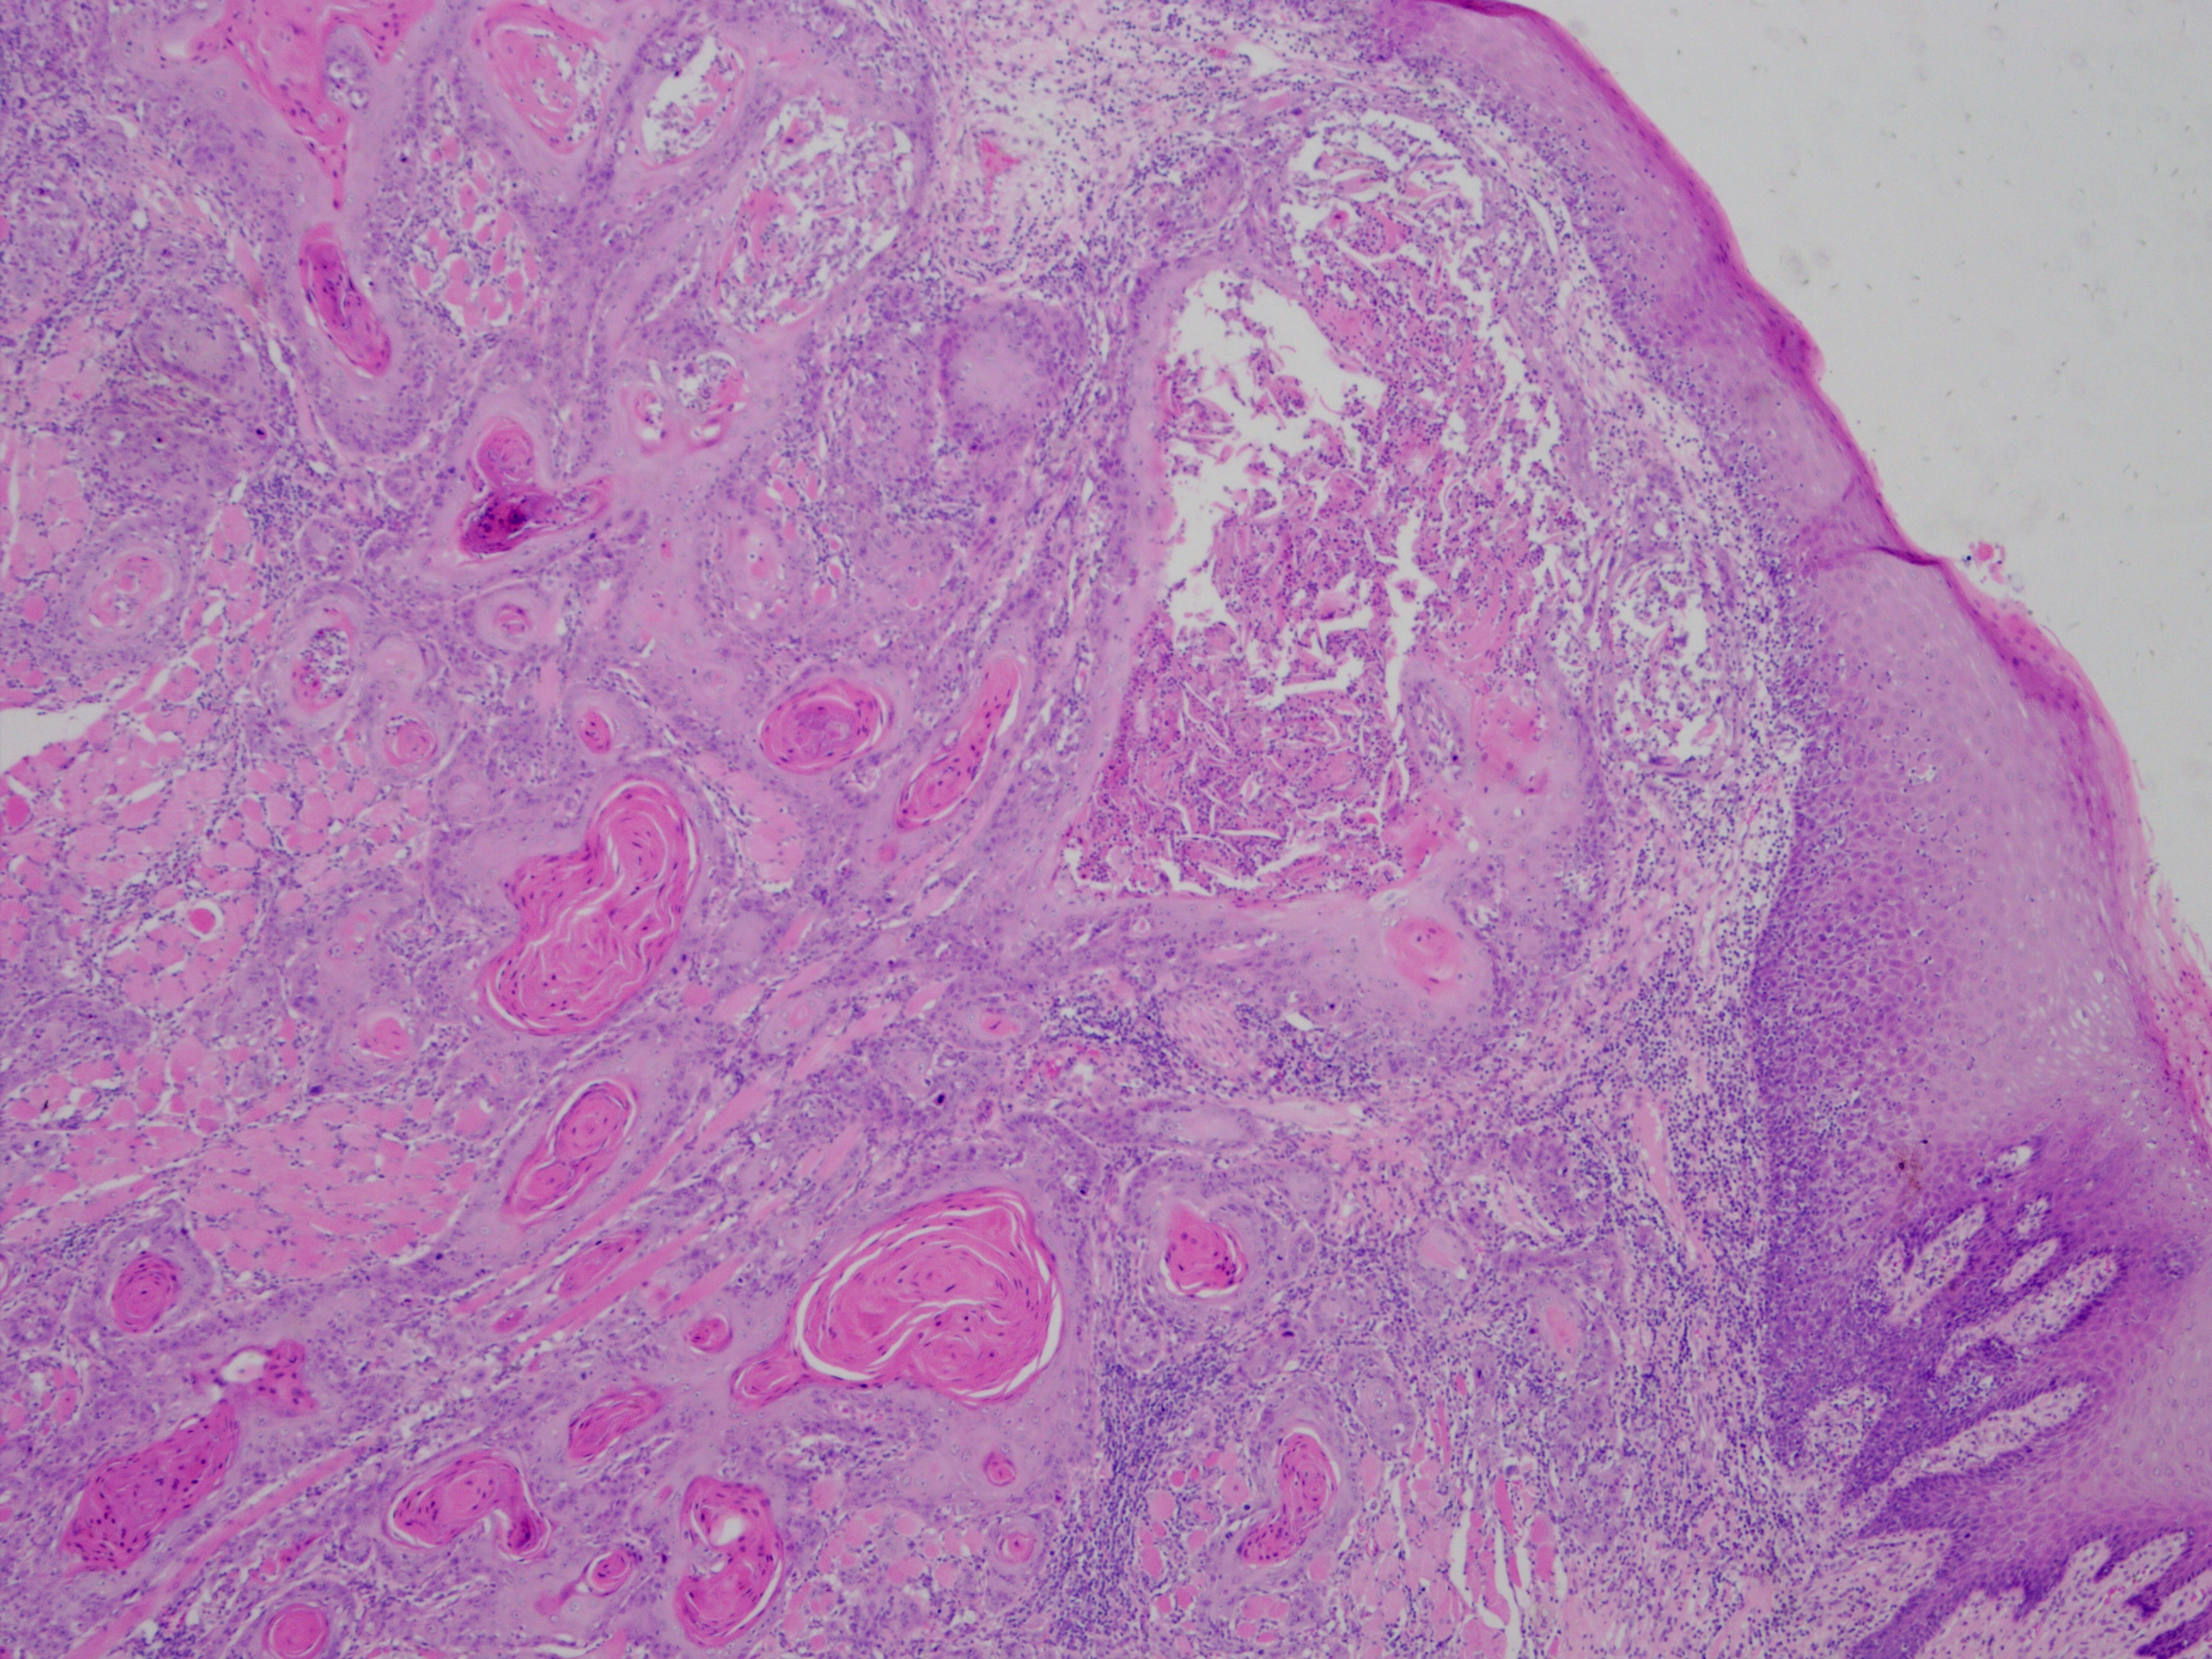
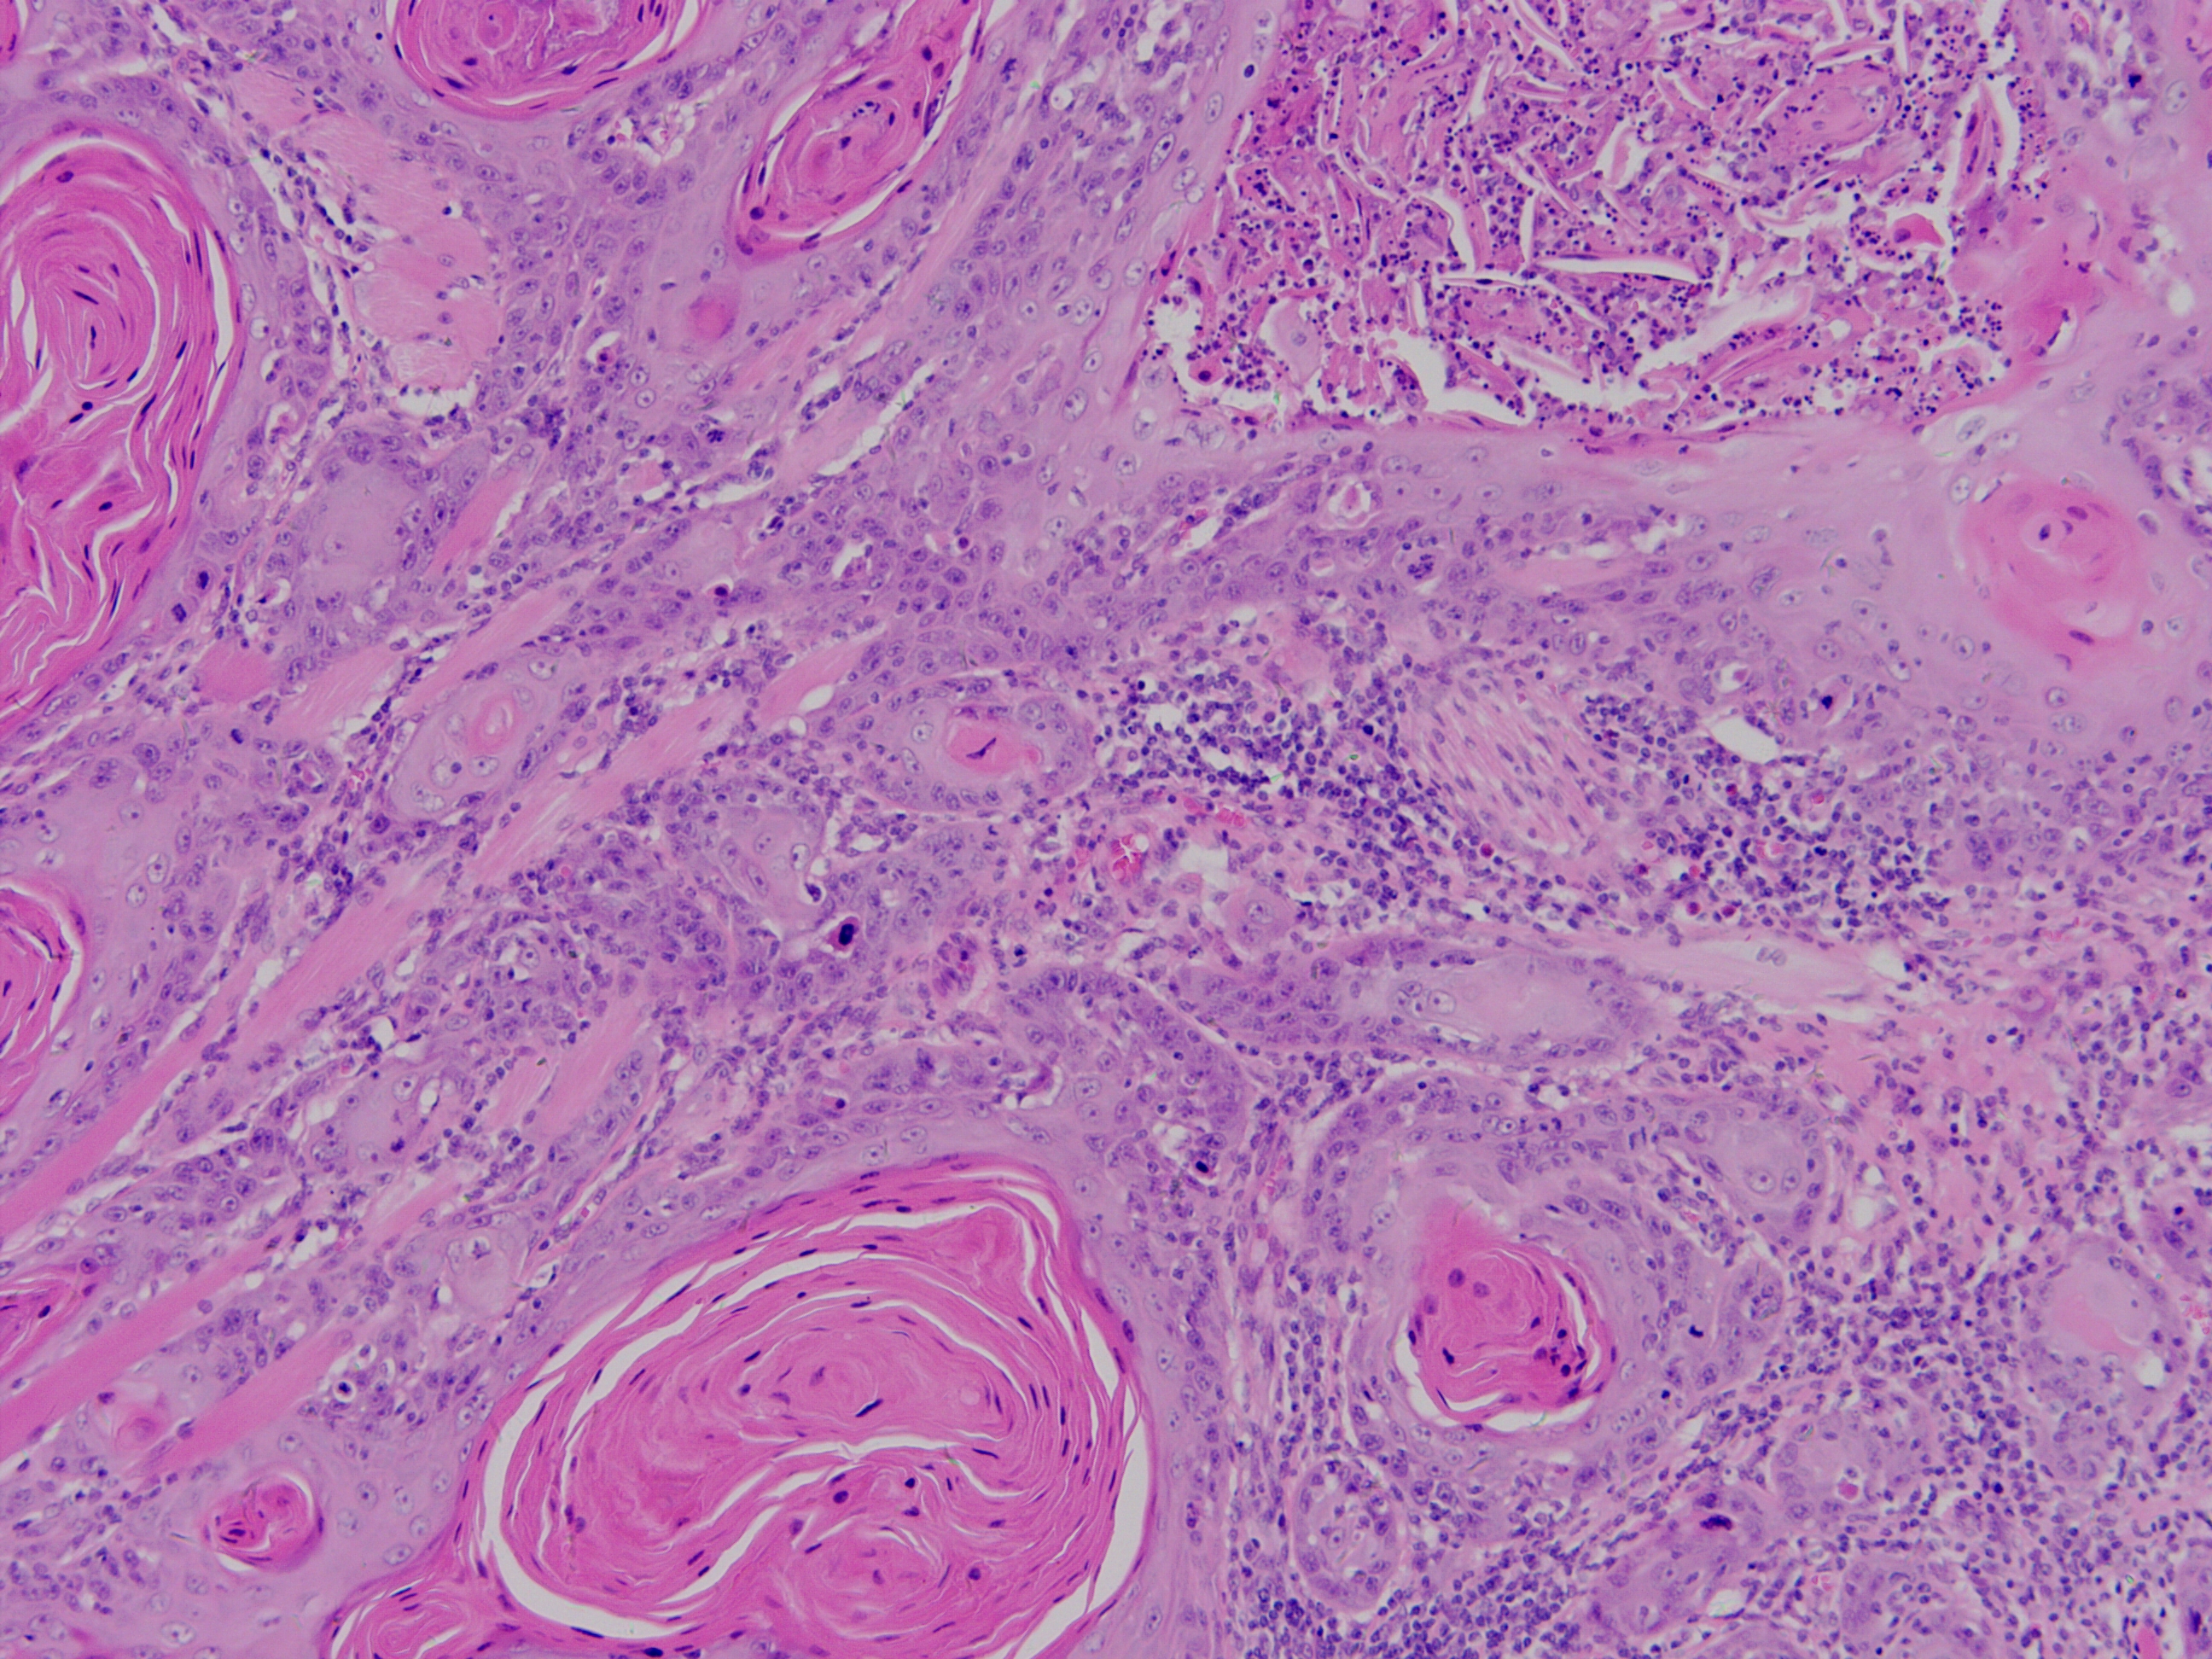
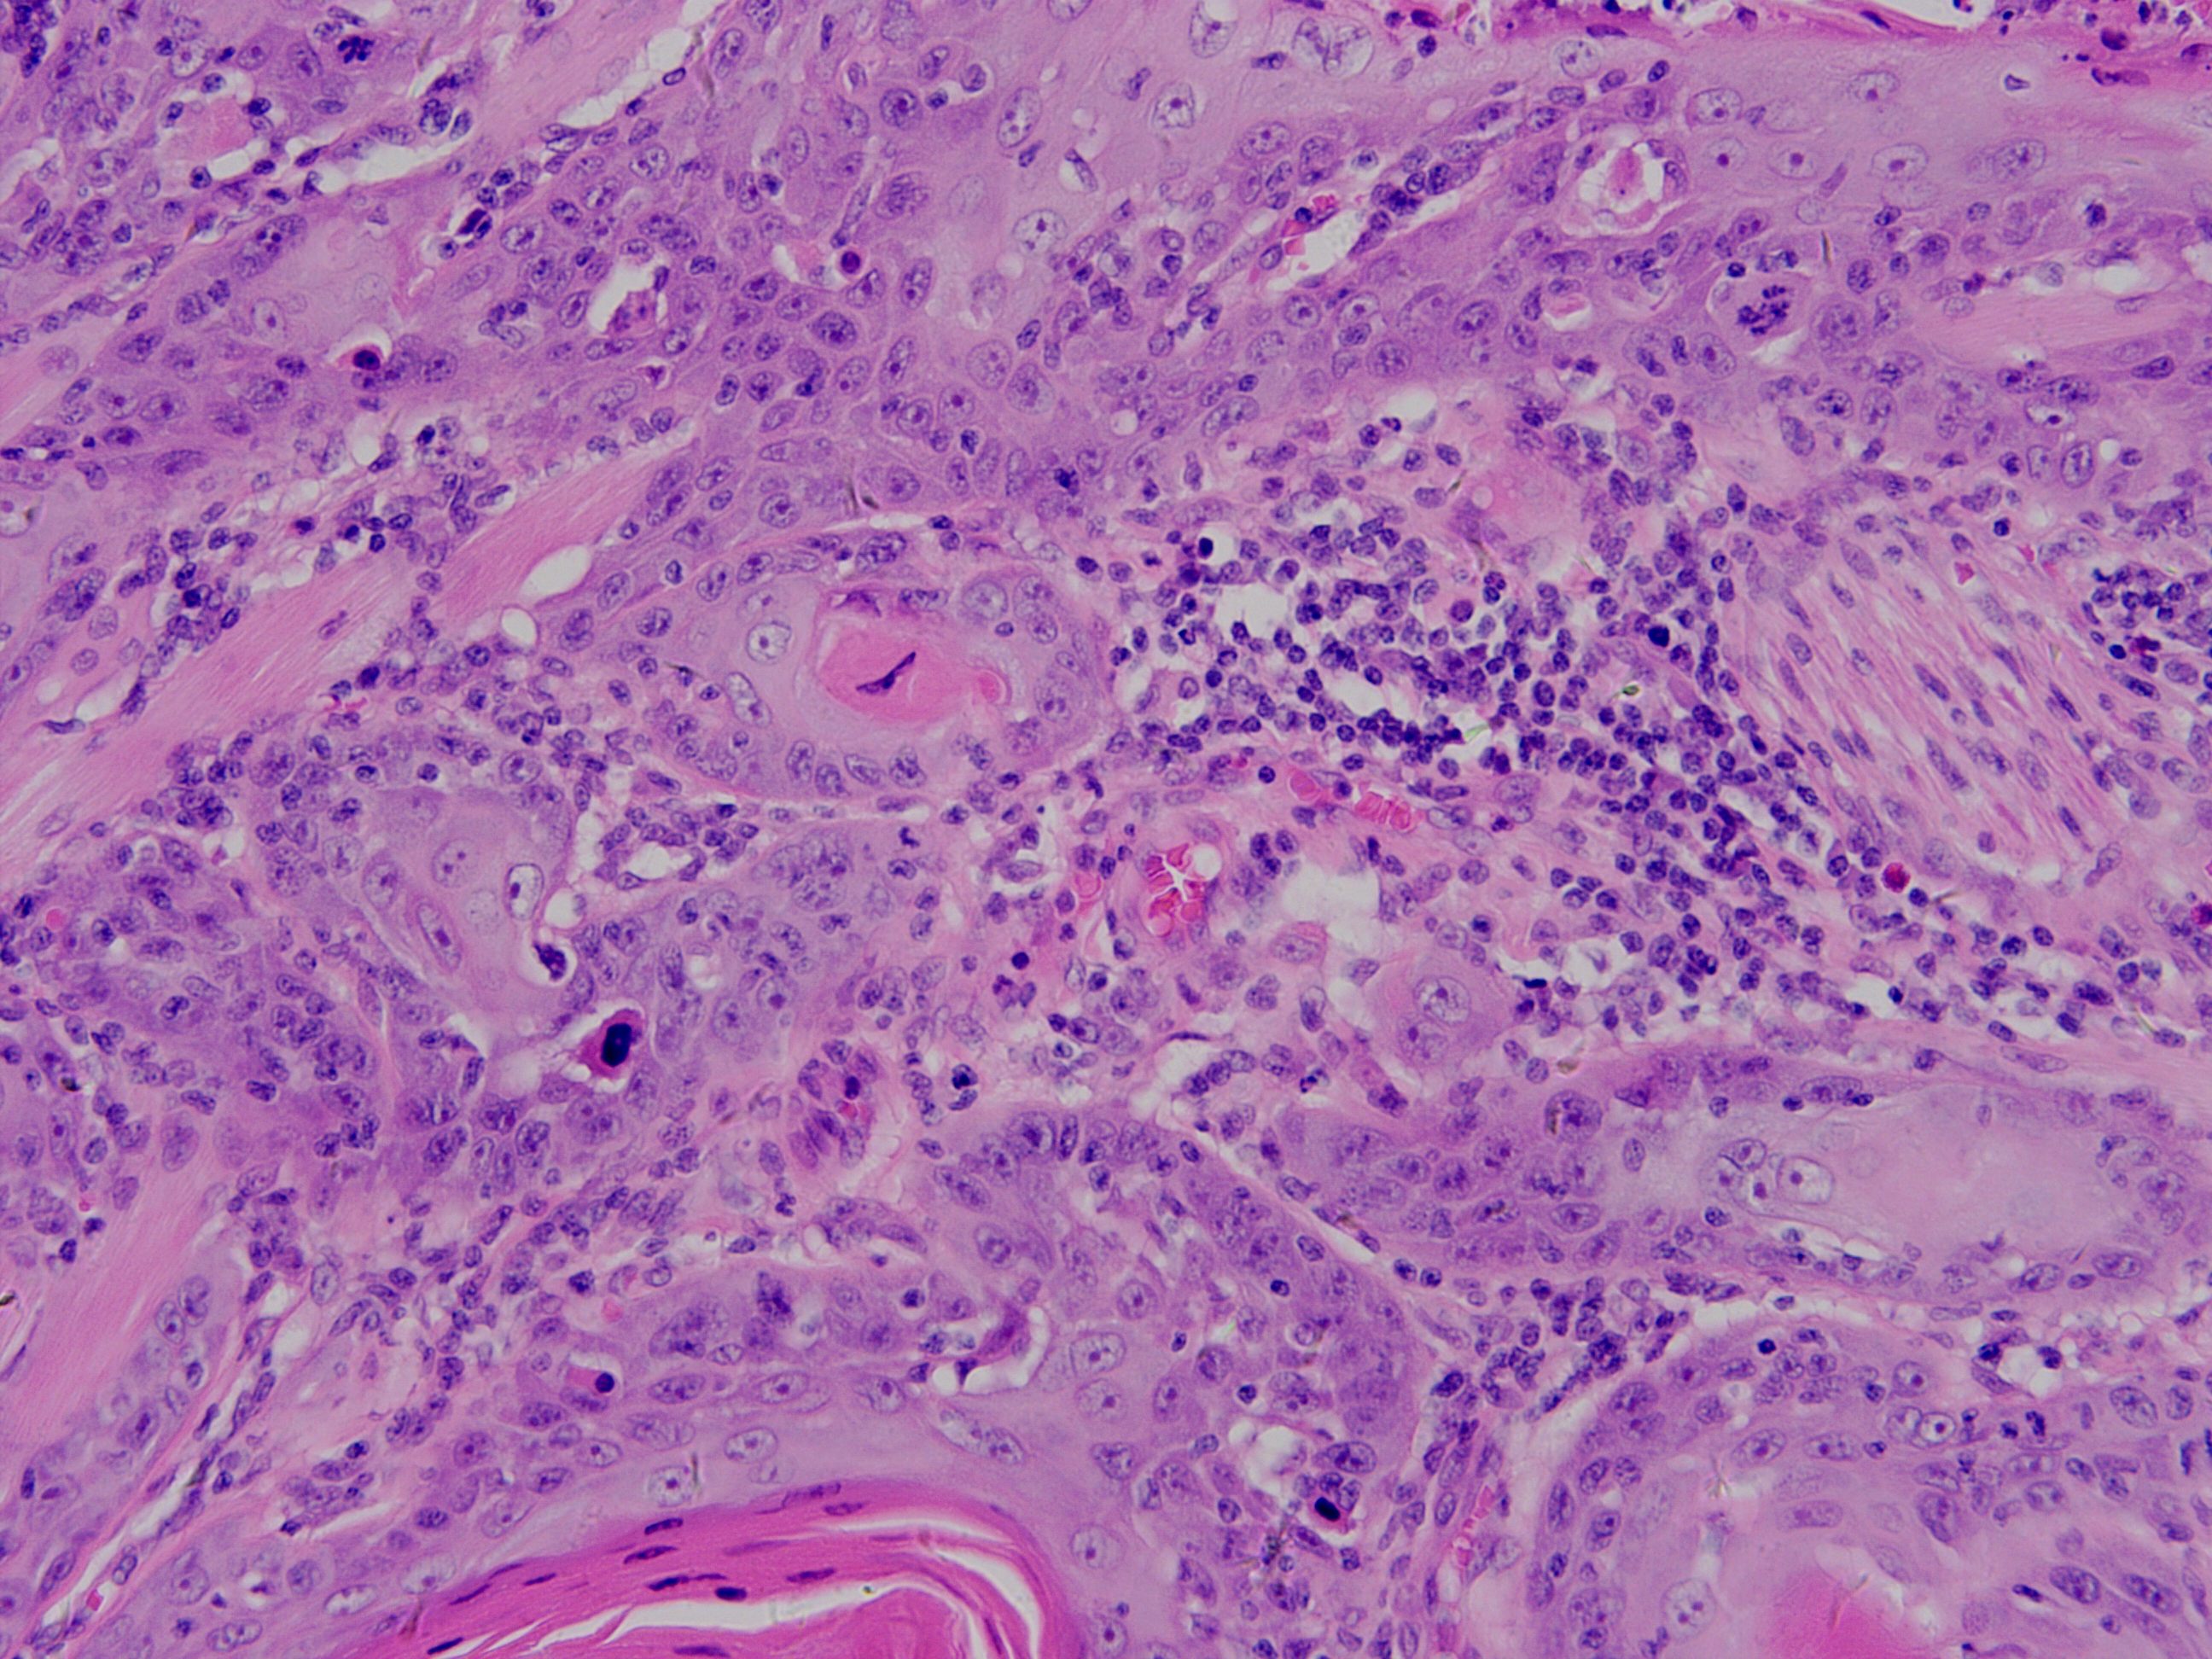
Formalin-fixed, paraffin-embedded tissue from the tongue, stained with H&E; three views of one area from the tumor using 4x, 10x and 20x objectives, in that order.
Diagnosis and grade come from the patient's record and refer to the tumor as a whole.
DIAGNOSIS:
Well differentiated squamous cell carcinoma of the tongue.